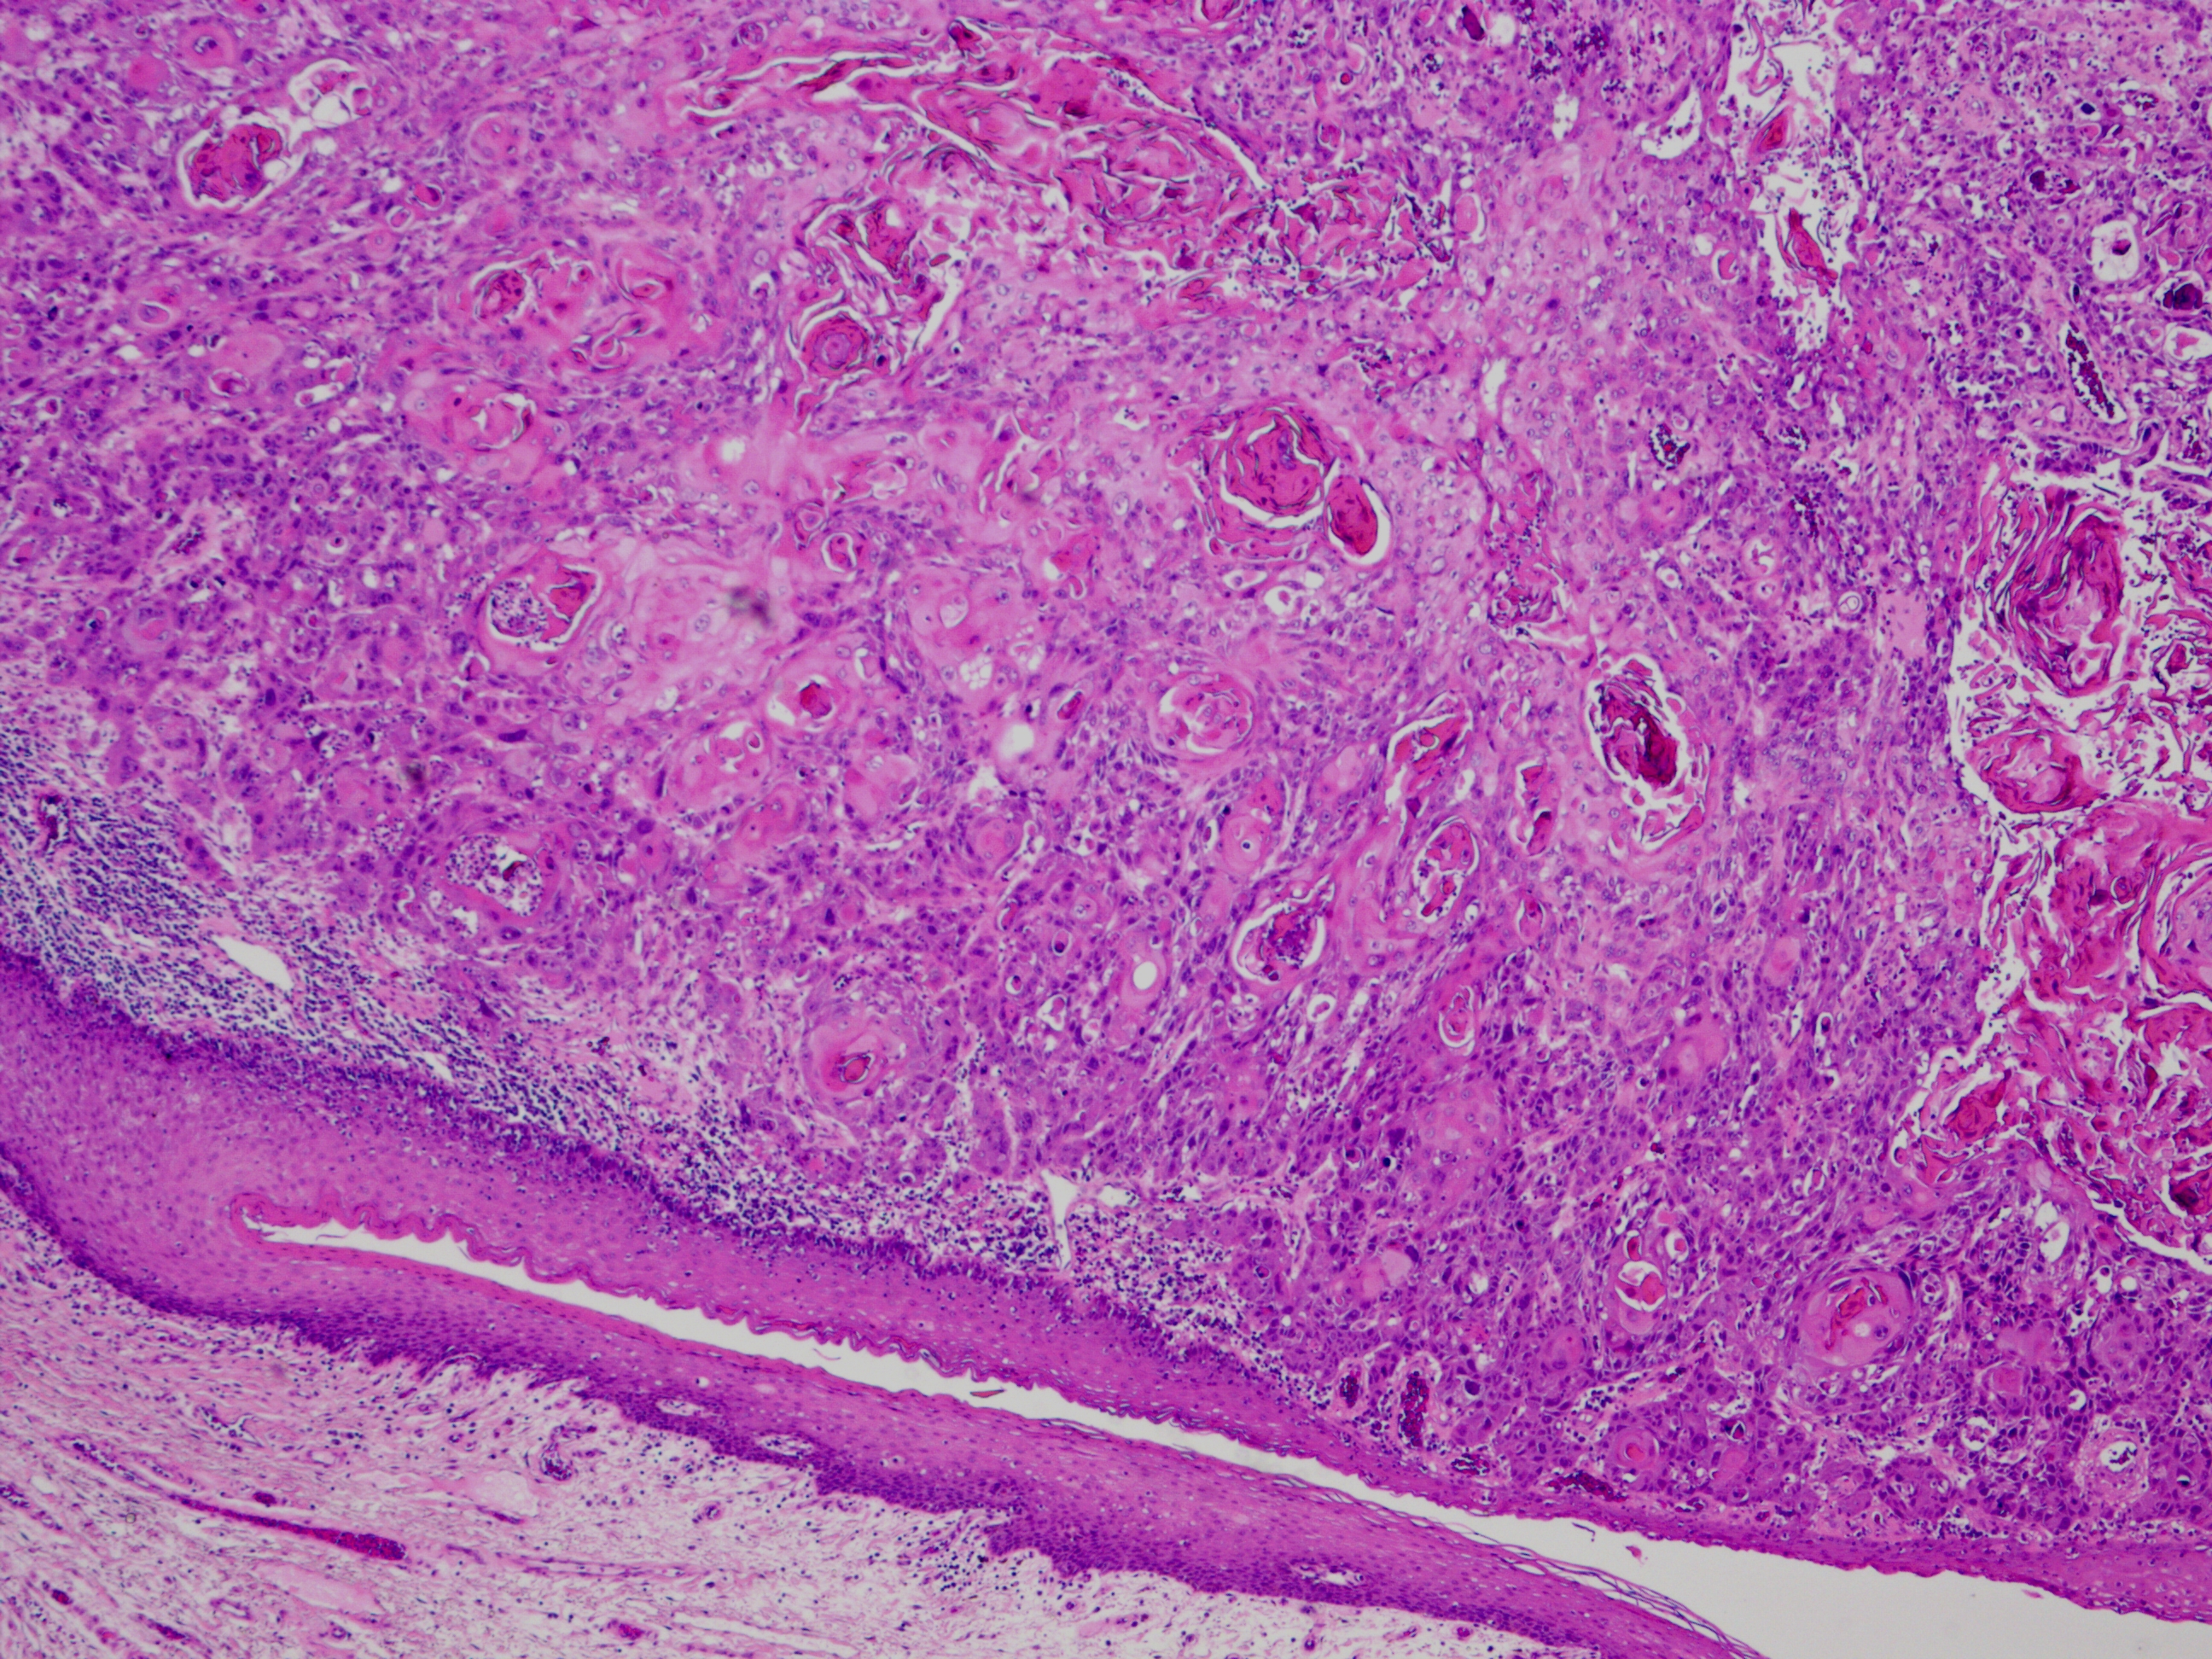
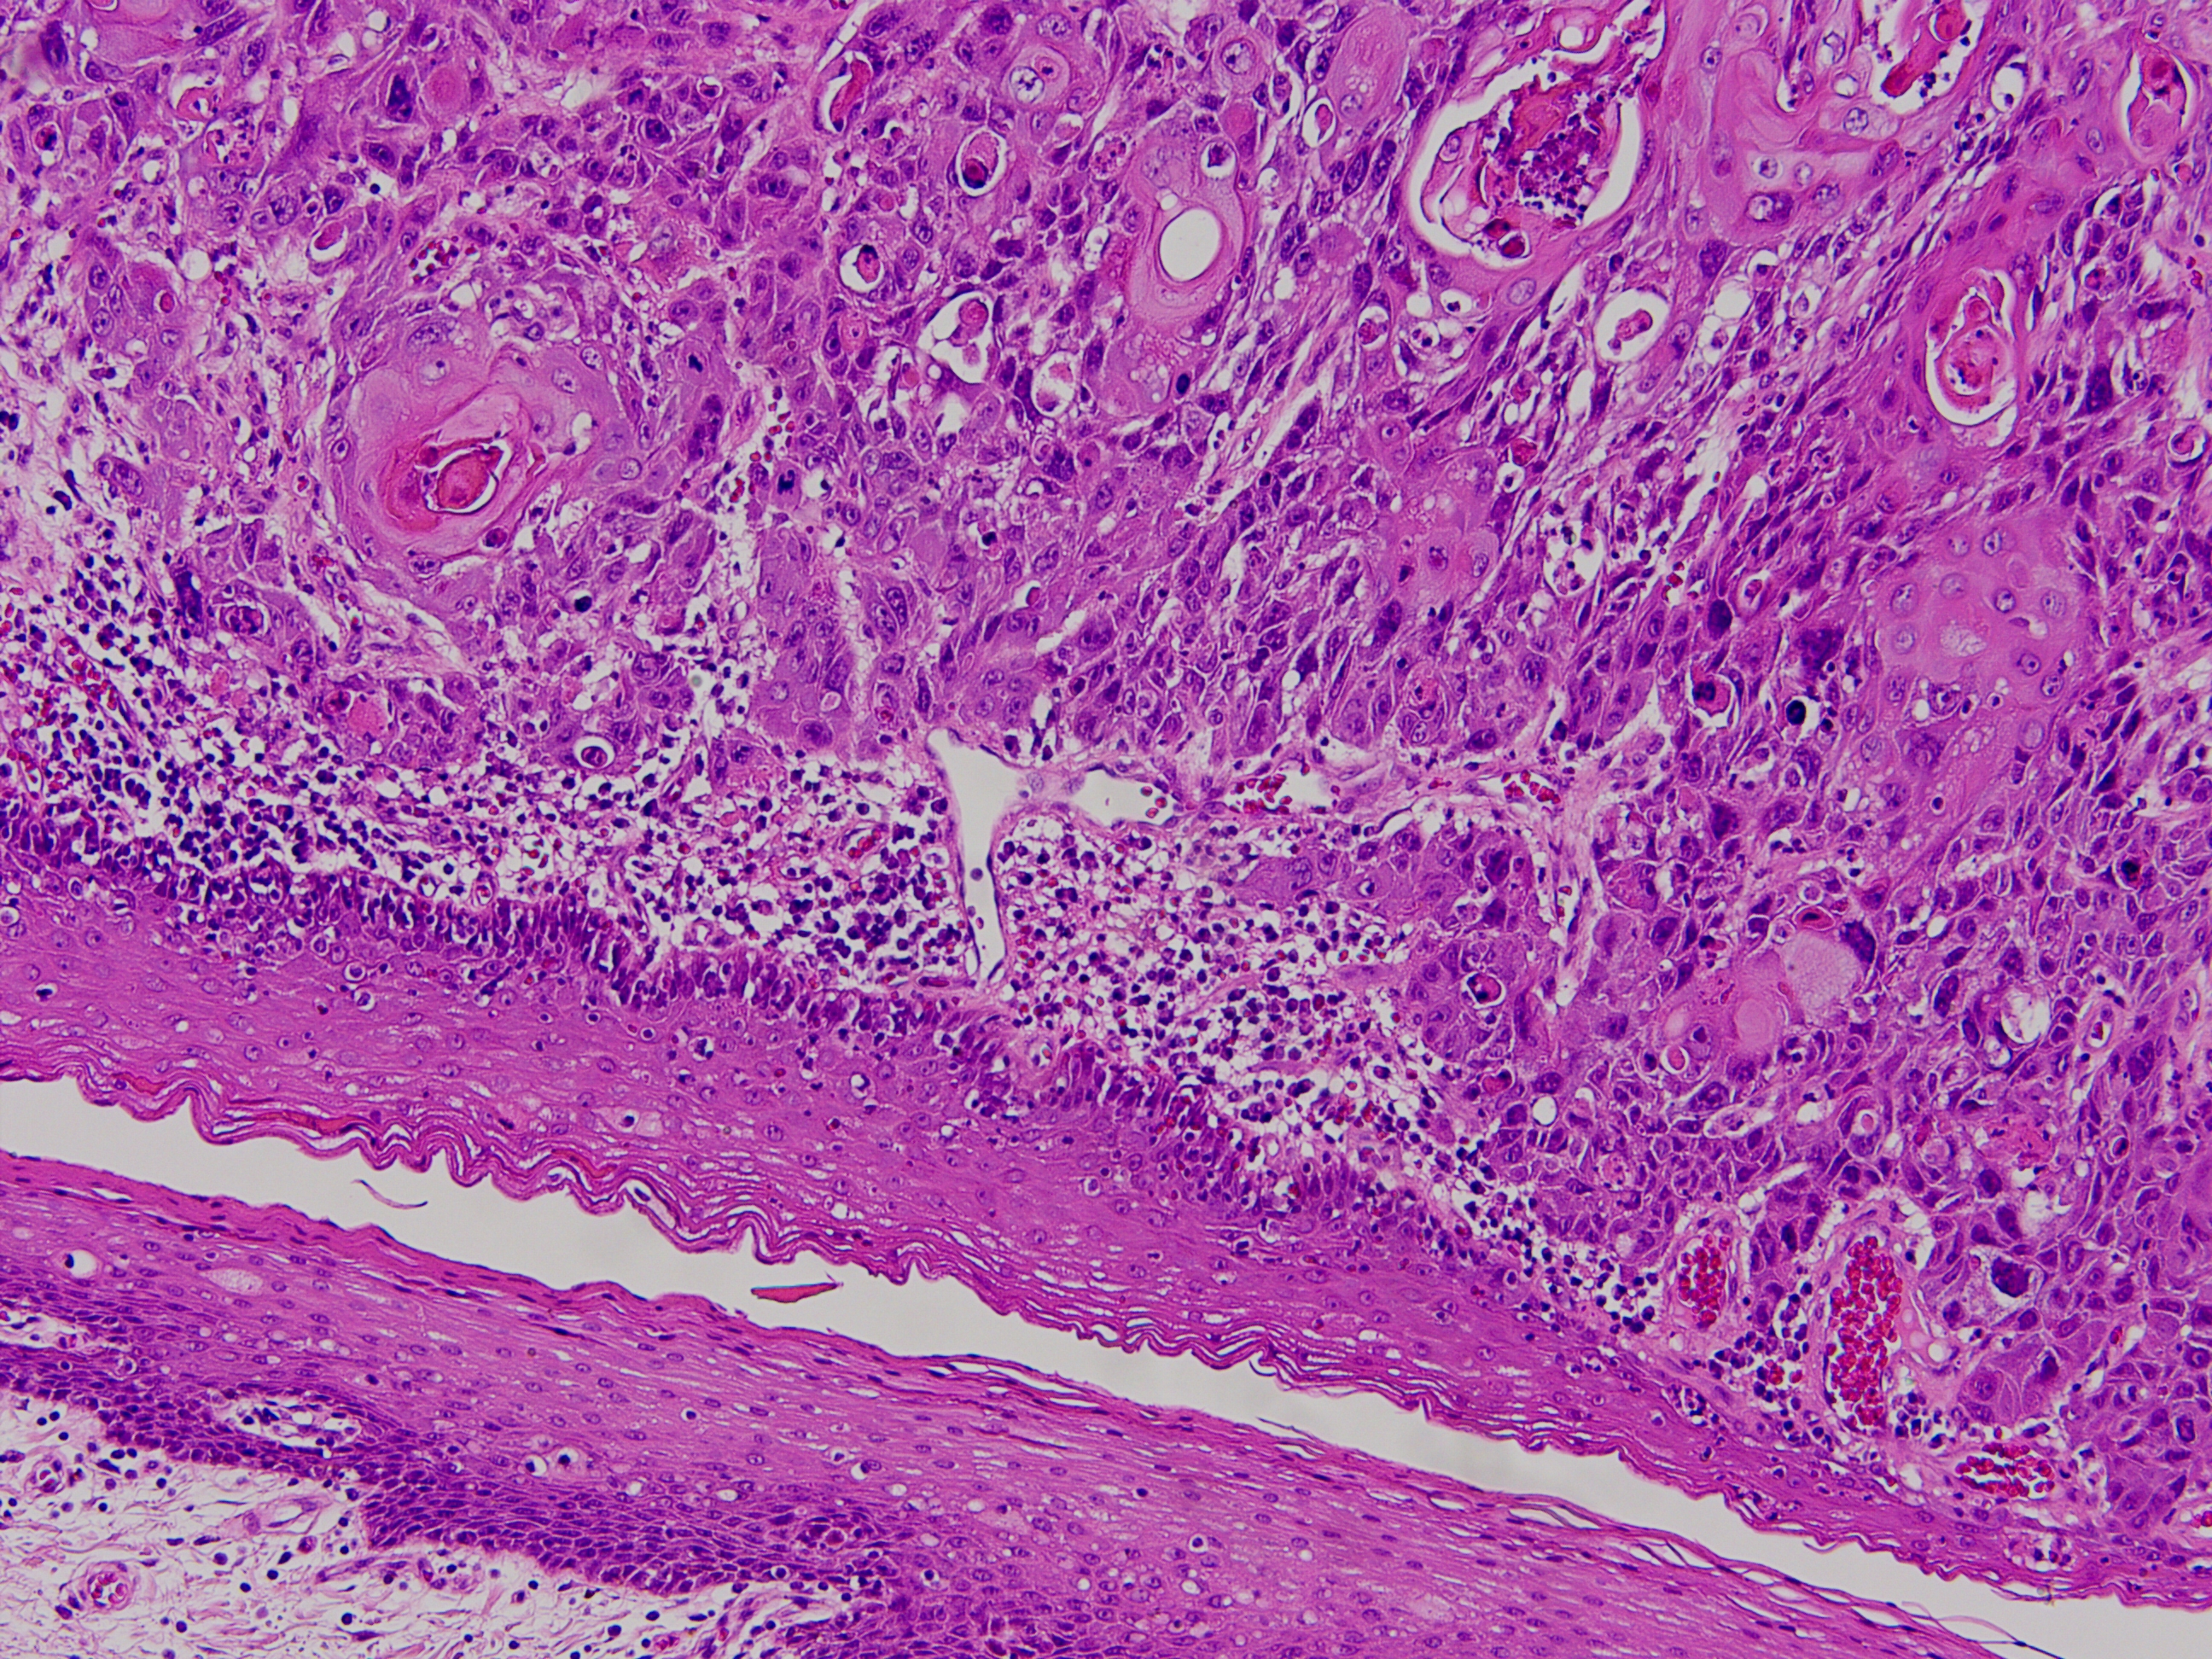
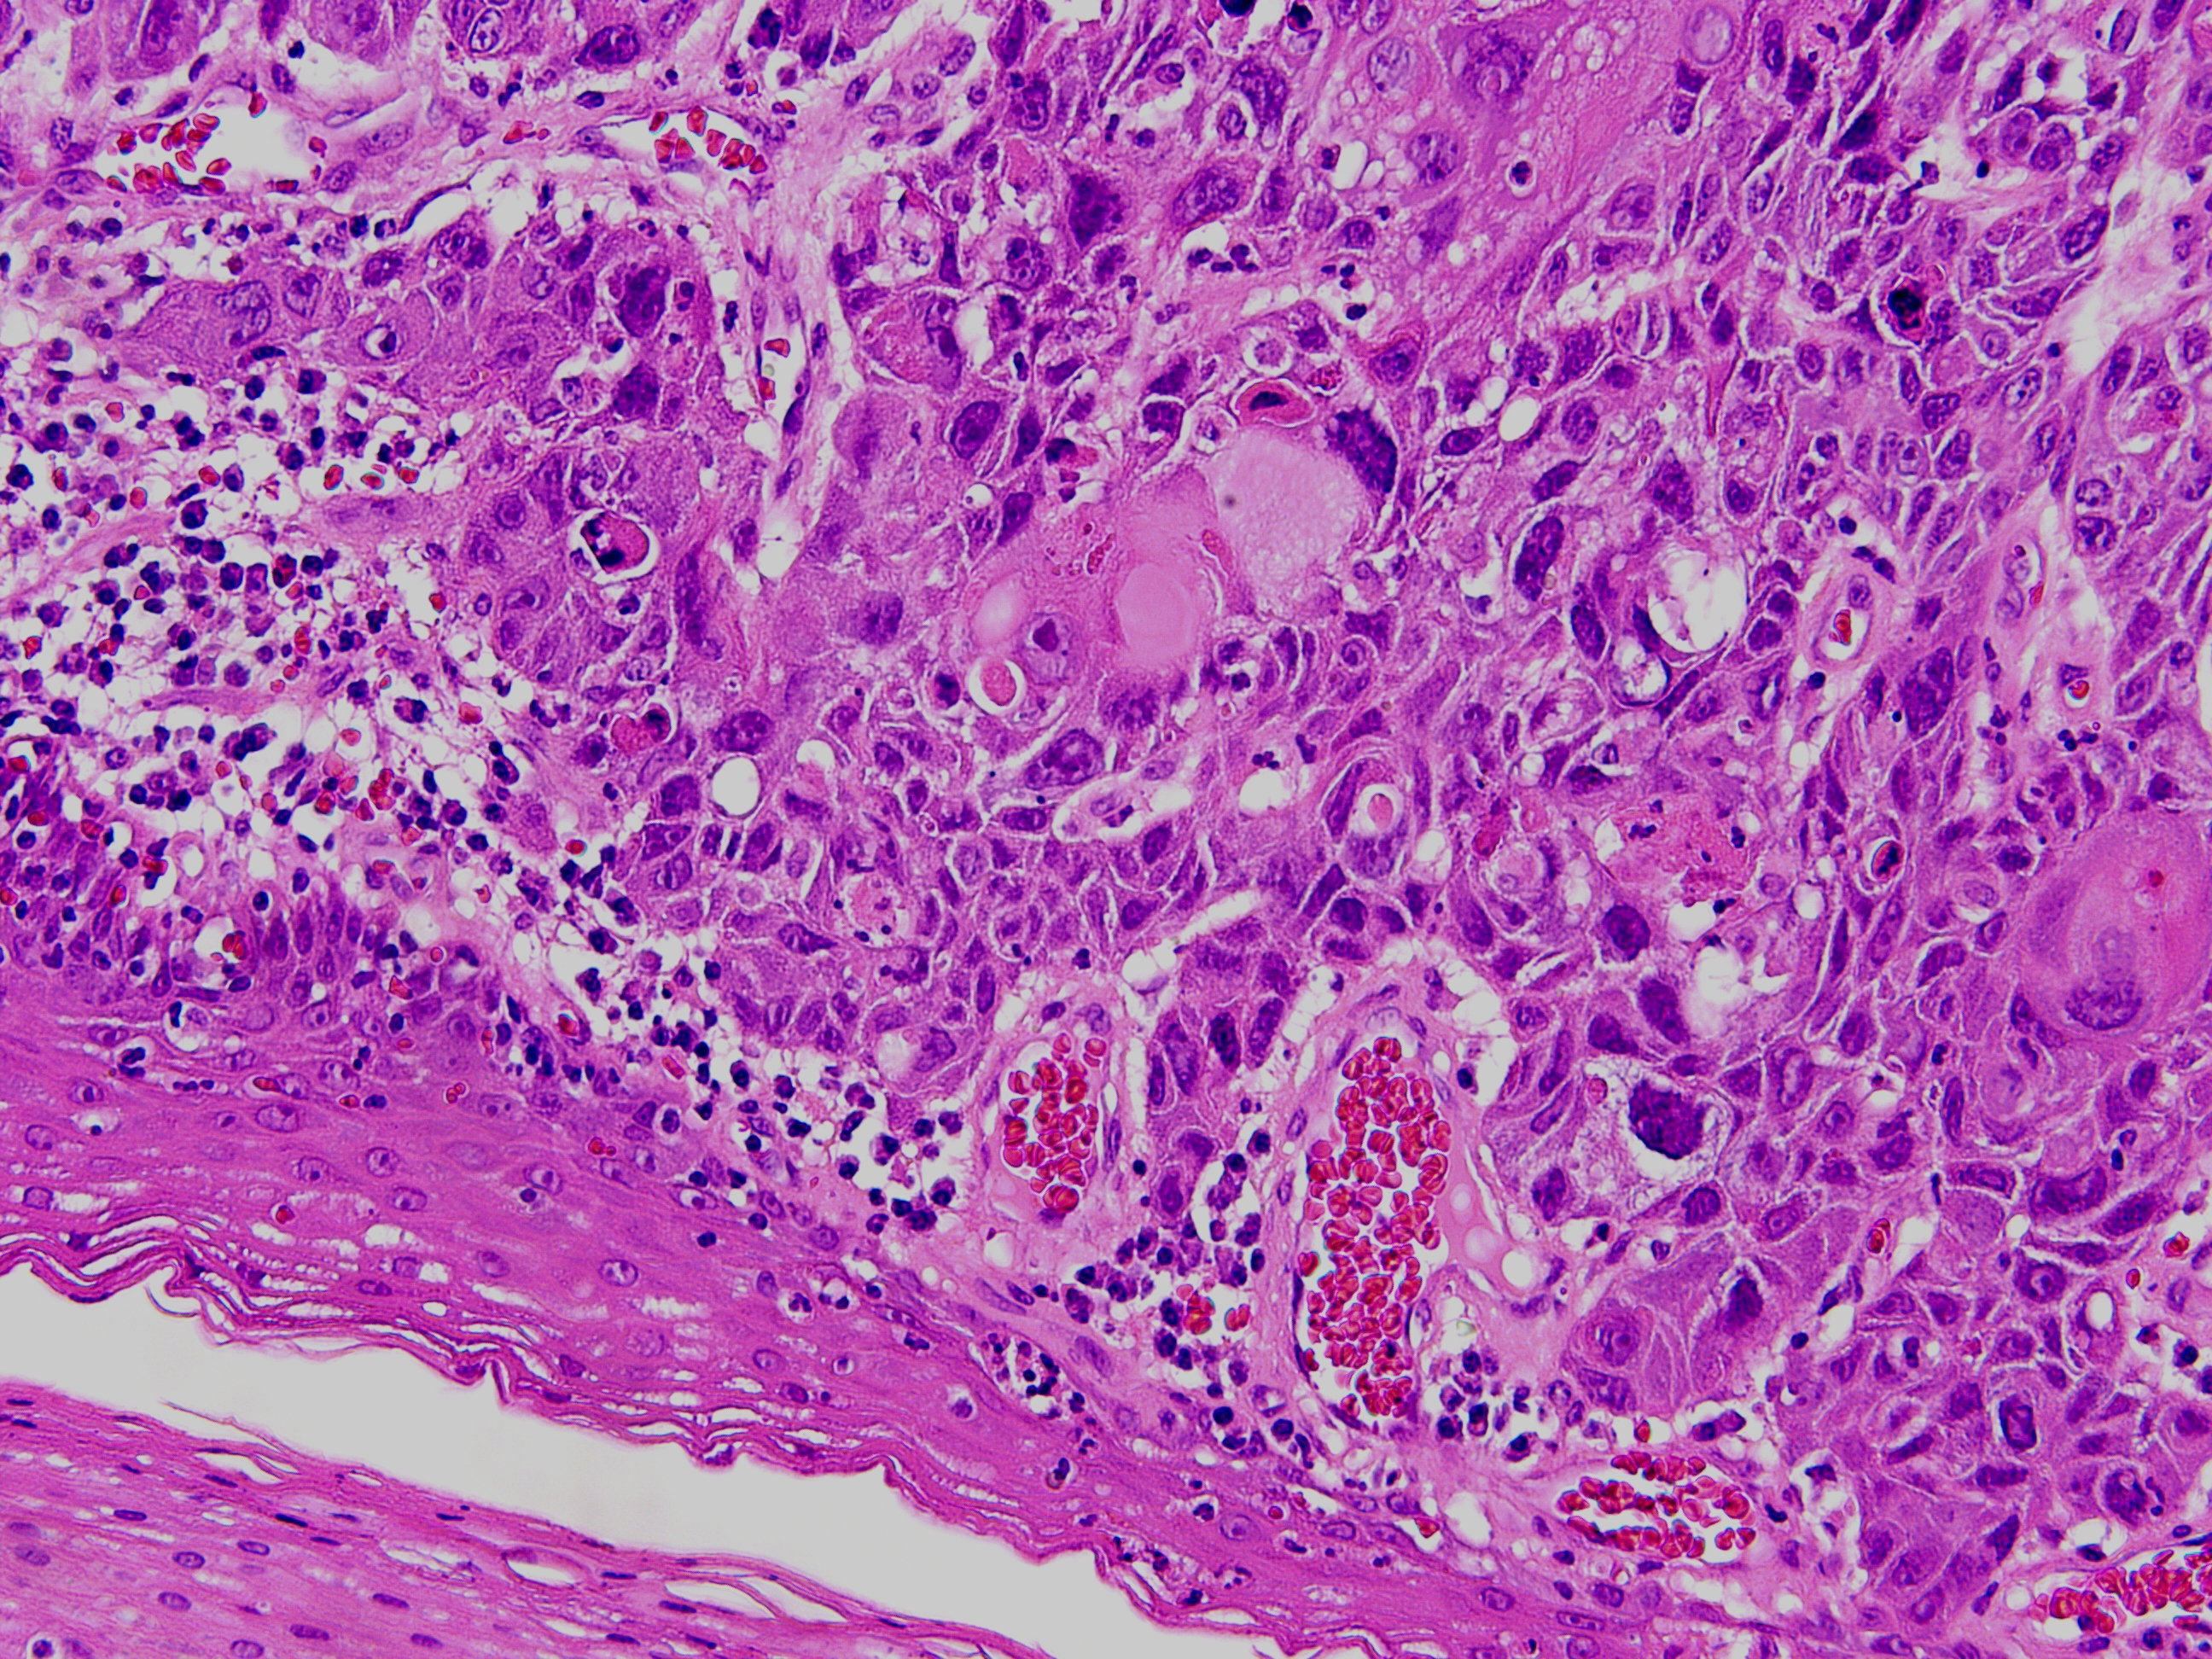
Histology of a lesion of the gingiva or jaw (H&E). The pathologist photographed the lesion at ×40, ×100 and ×200, in that order.
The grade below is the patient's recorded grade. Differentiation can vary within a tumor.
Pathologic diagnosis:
Oral squamous cell carcinoma, poorly differentiated.